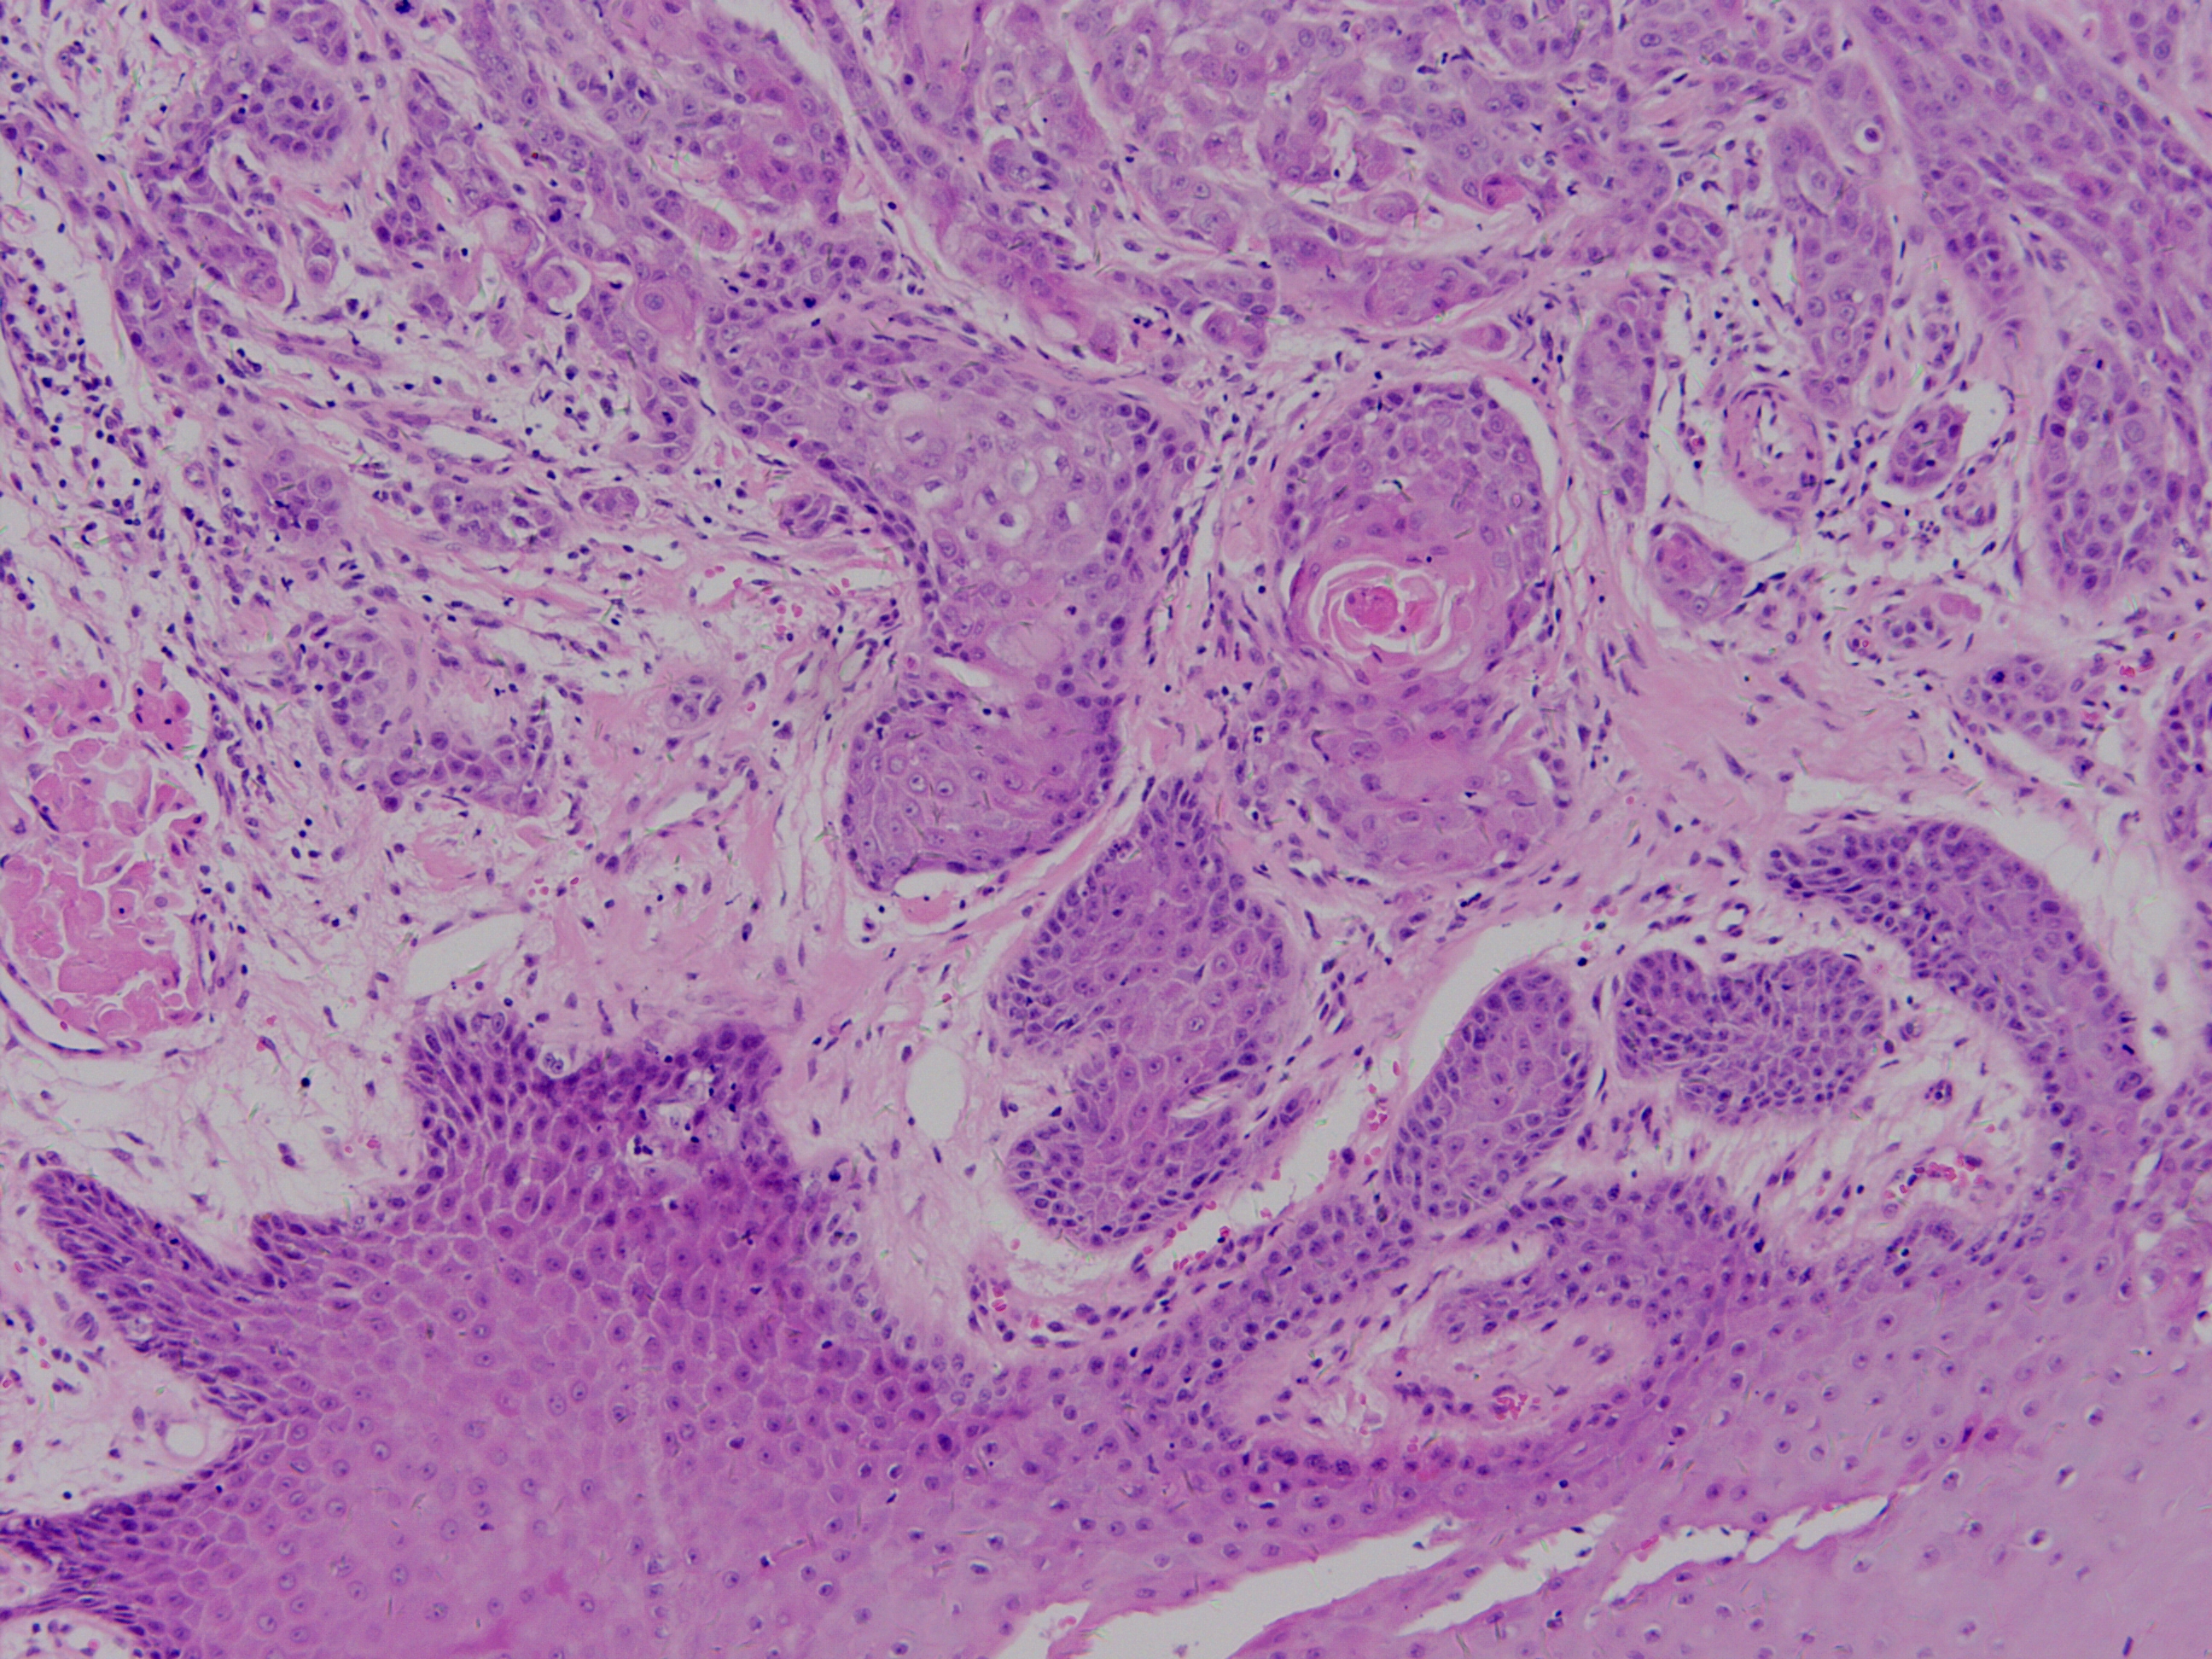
Above: original magnification x100.
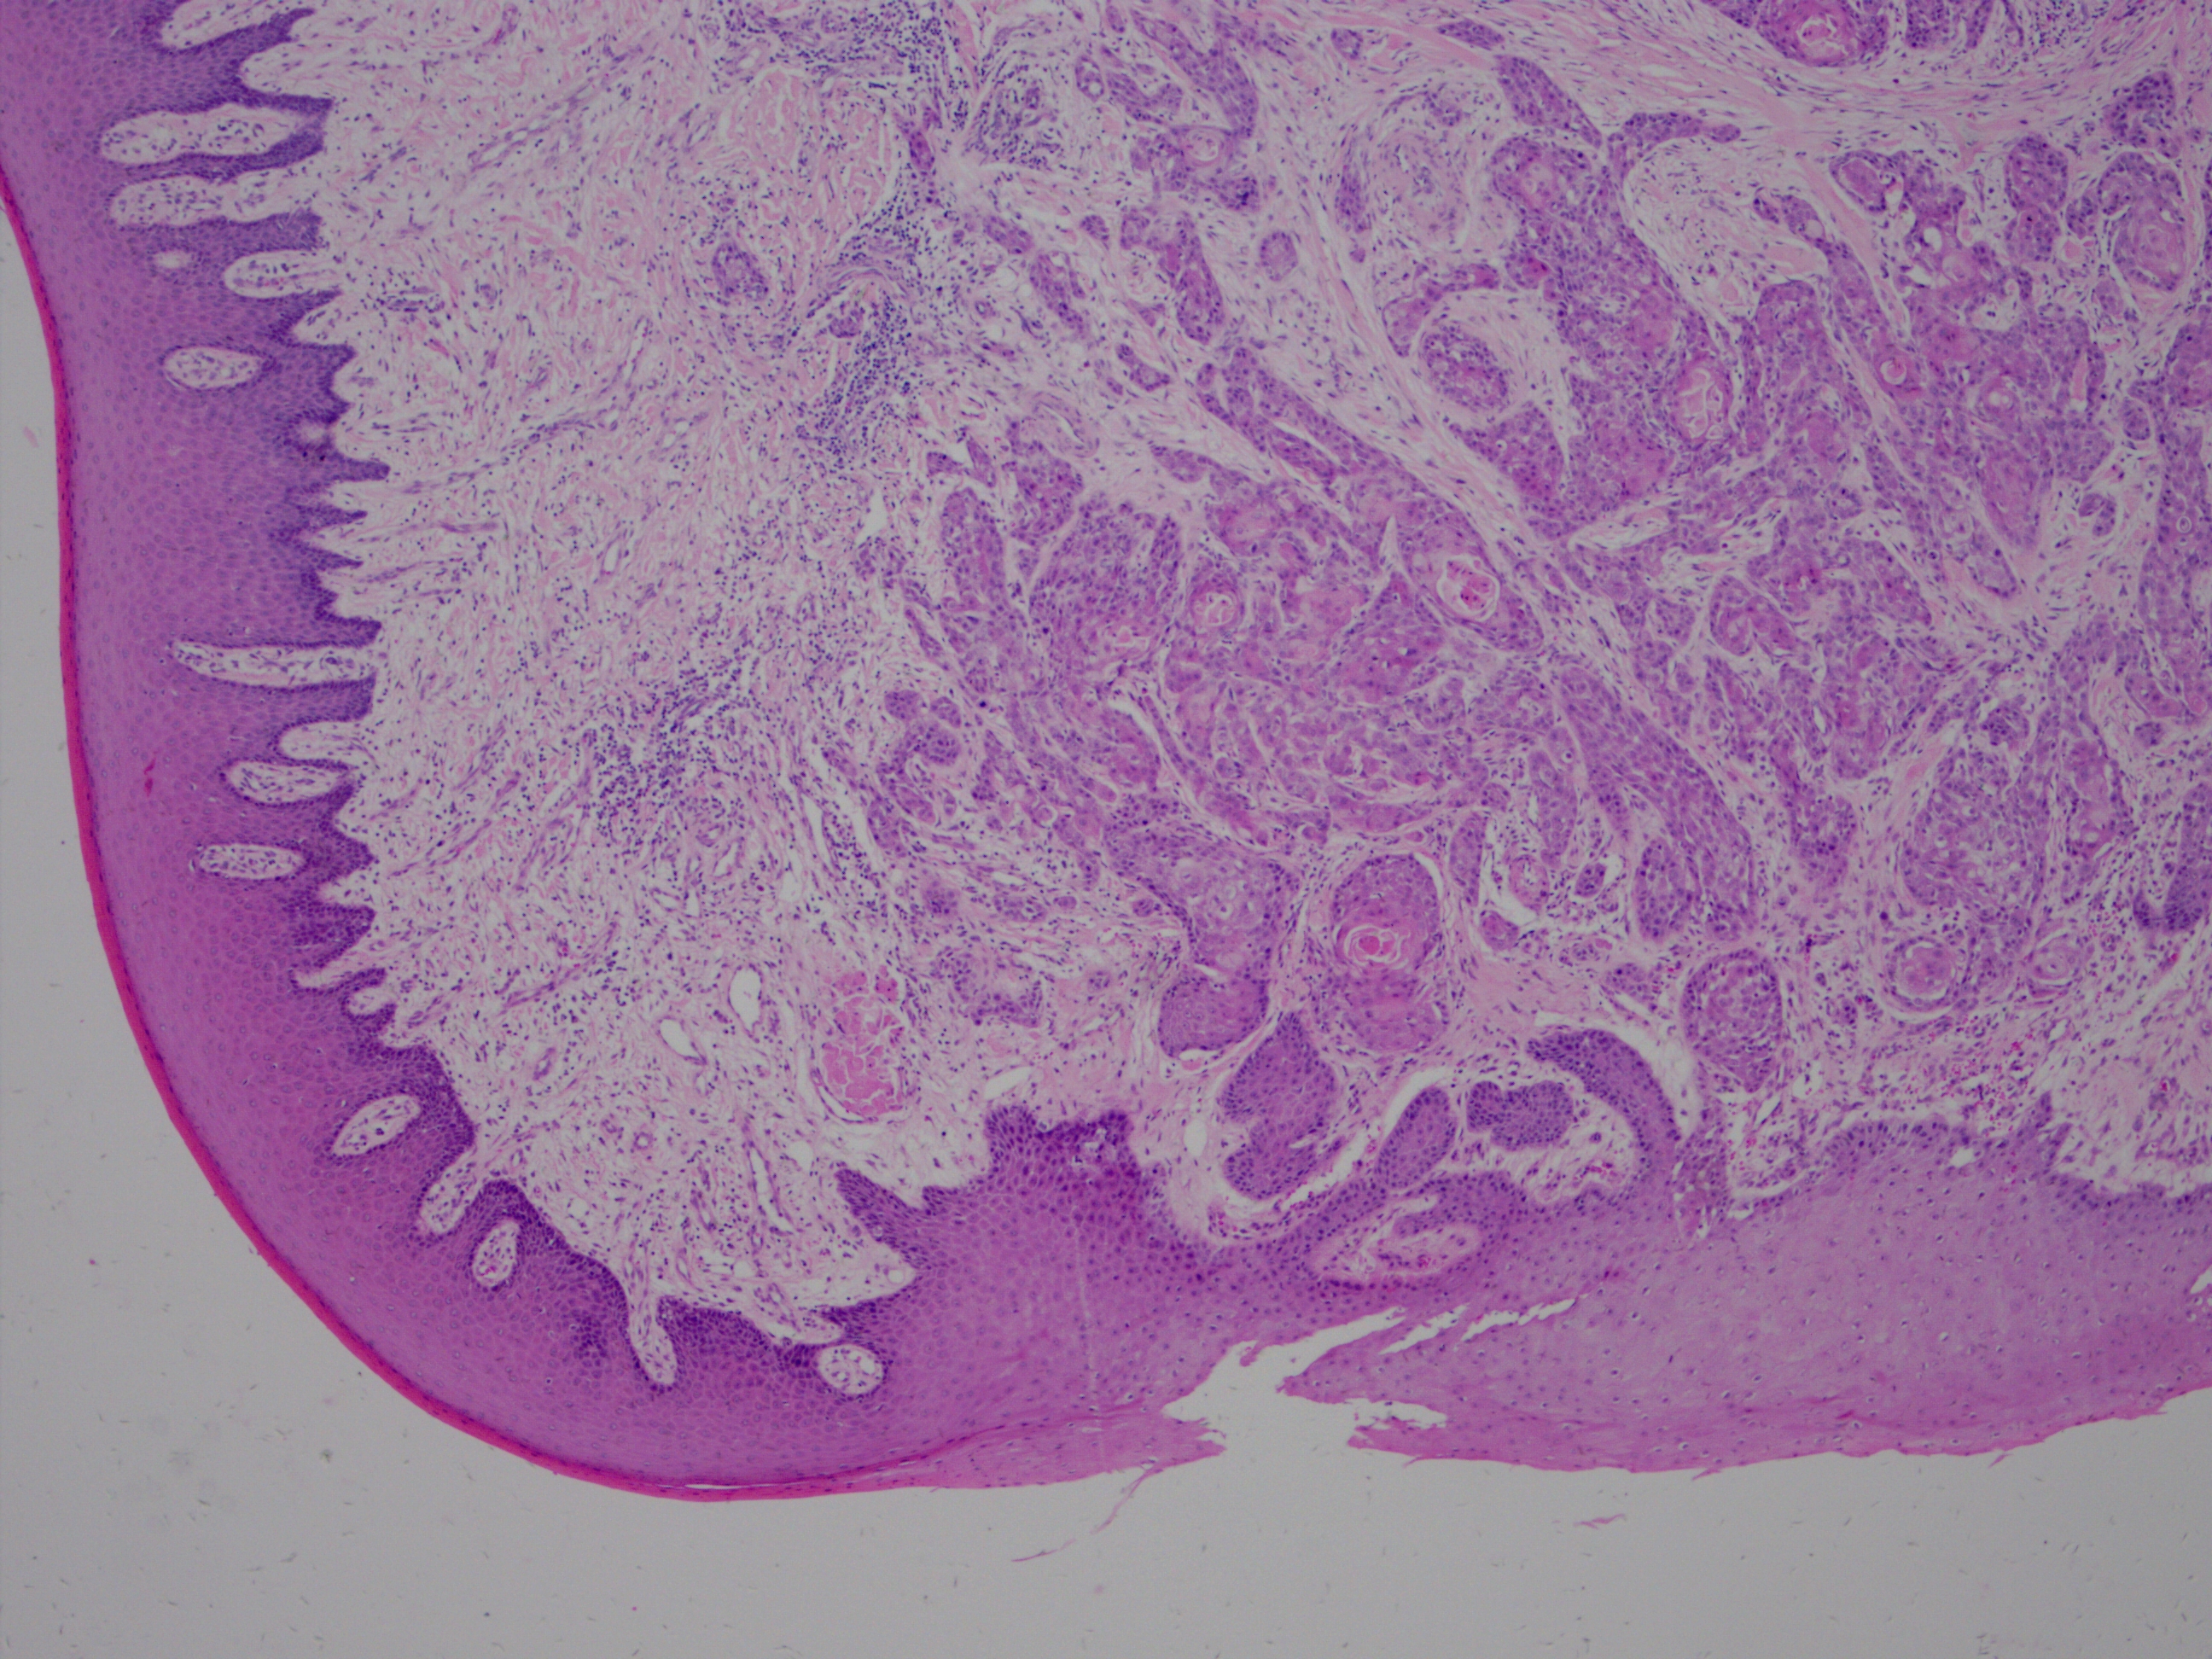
Above: original magnification x40.
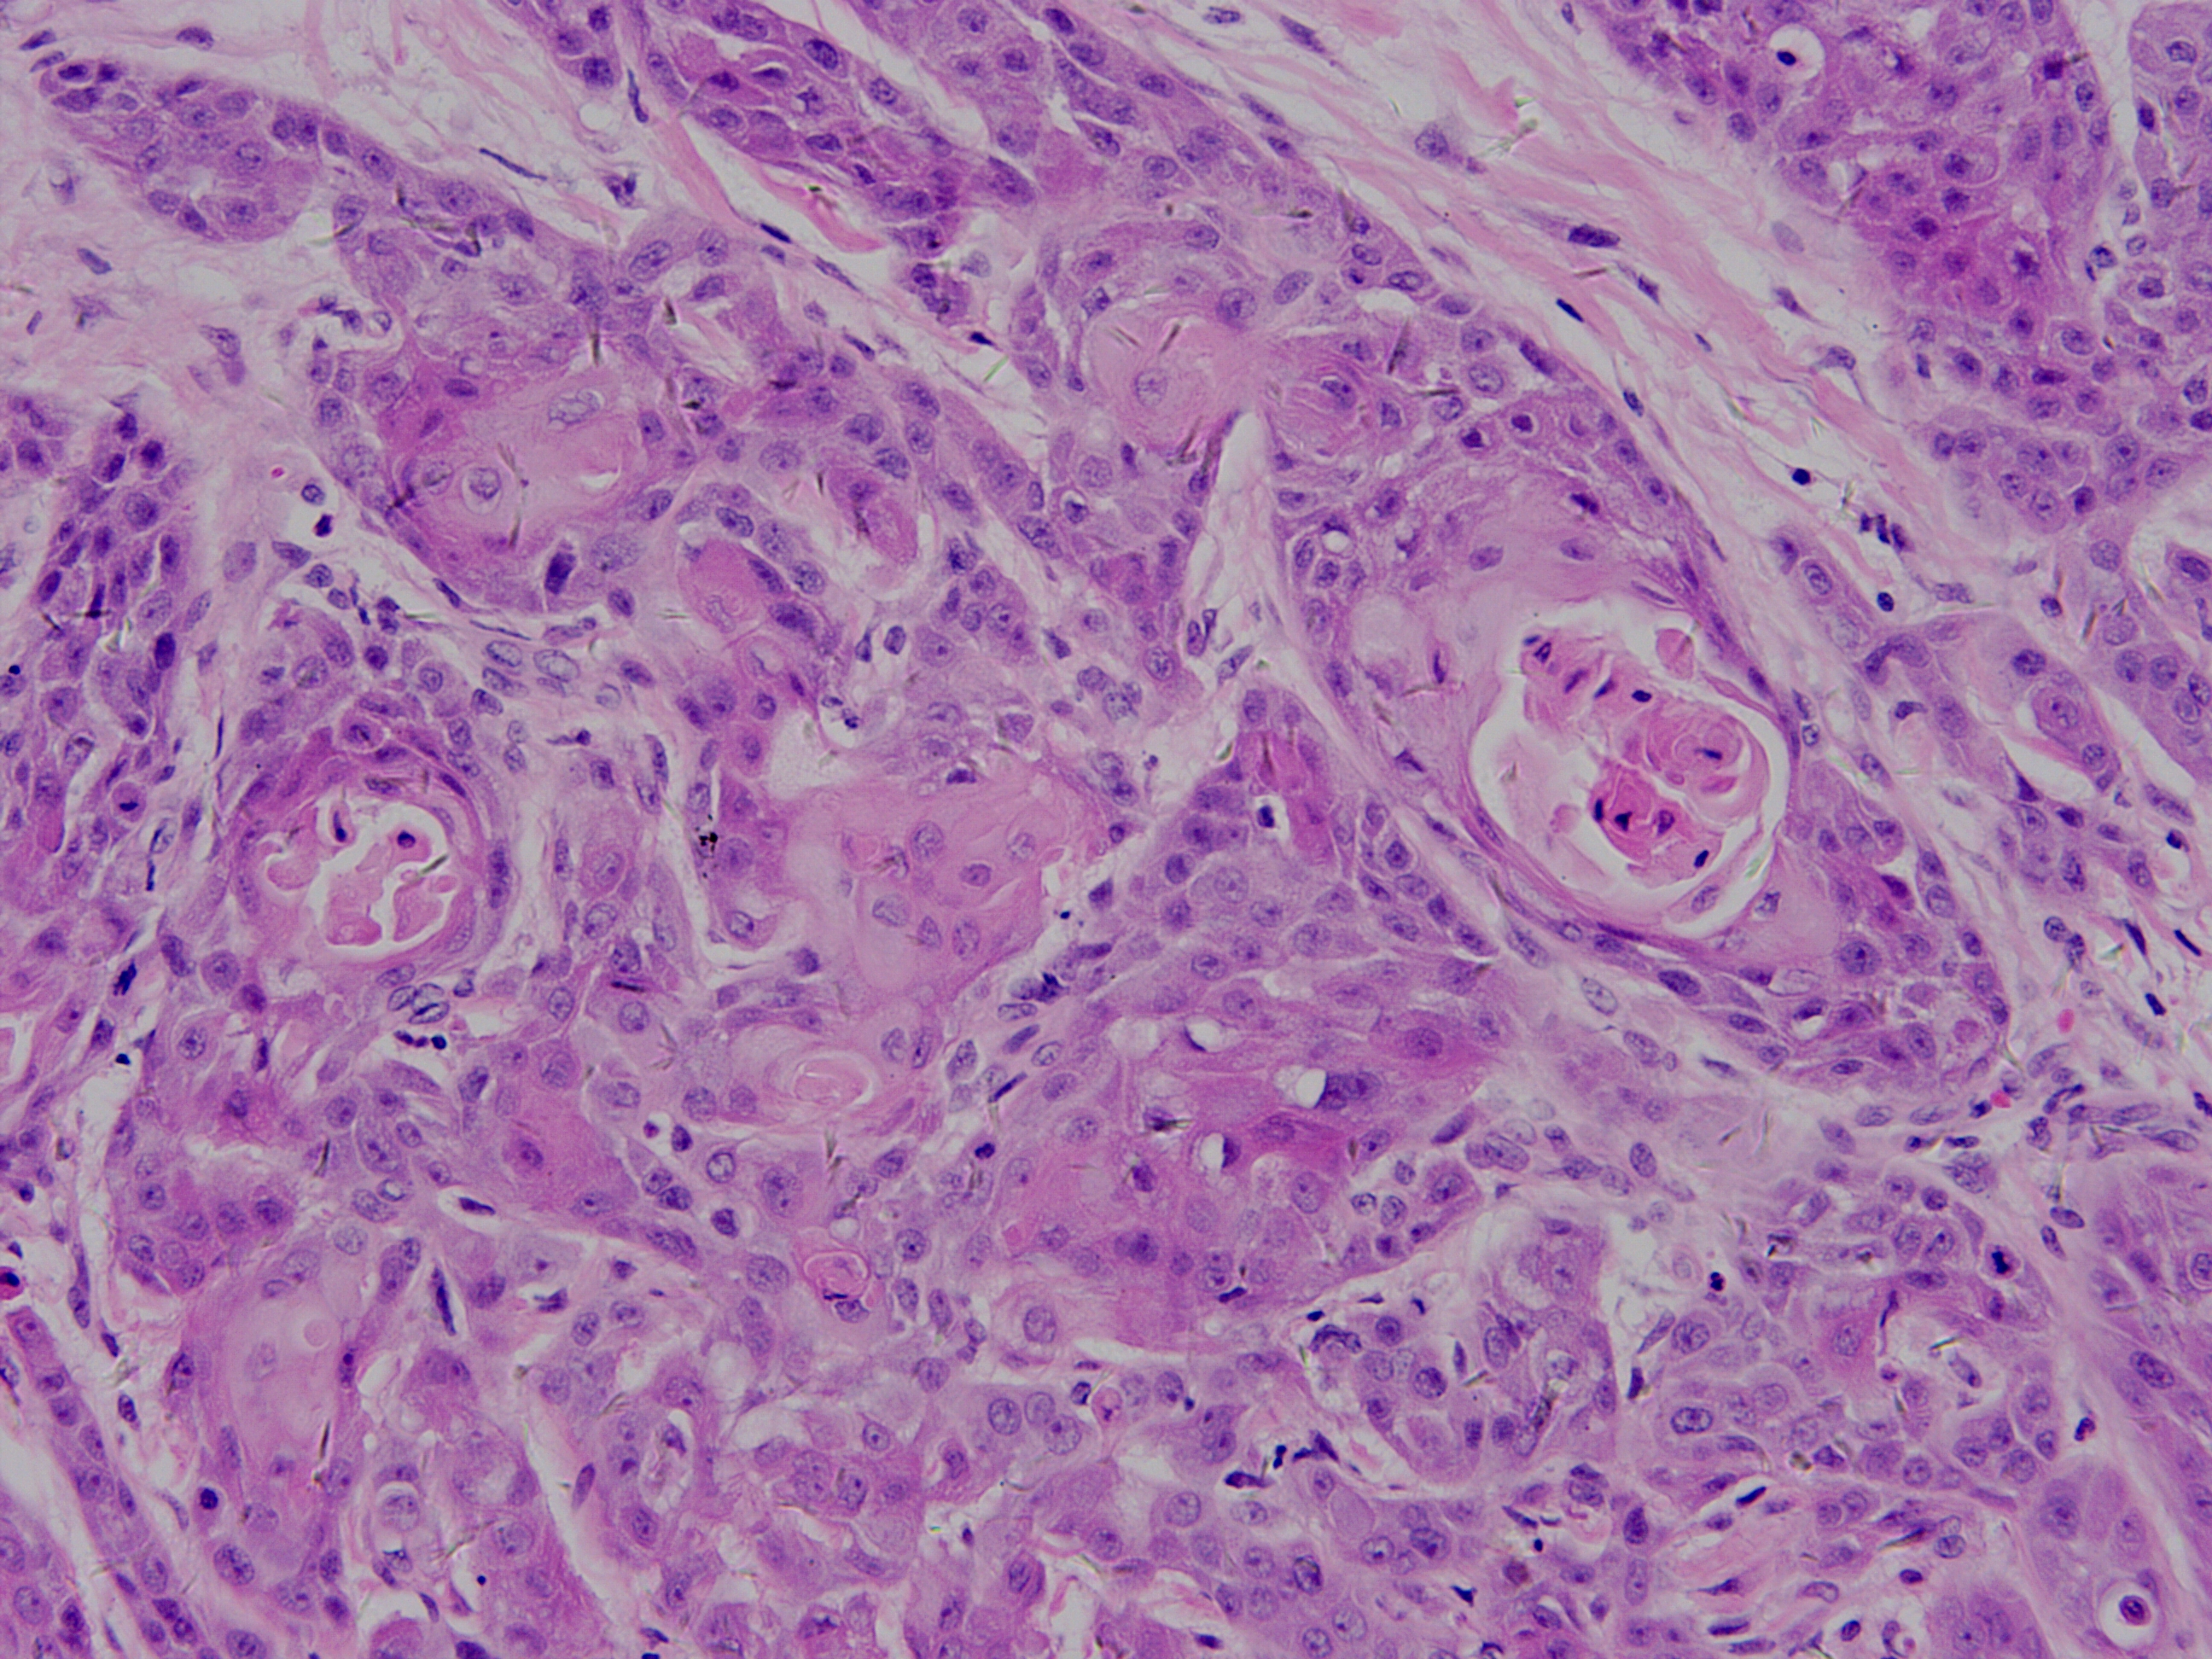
Above: original magnification x200.
Paraffin section from the mouth or throat, H&E: three microscope photos from the lesion.
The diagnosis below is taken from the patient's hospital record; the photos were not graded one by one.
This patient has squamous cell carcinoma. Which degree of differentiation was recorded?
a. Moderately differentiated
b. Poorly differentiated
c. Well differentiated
Well differentiated (option c).